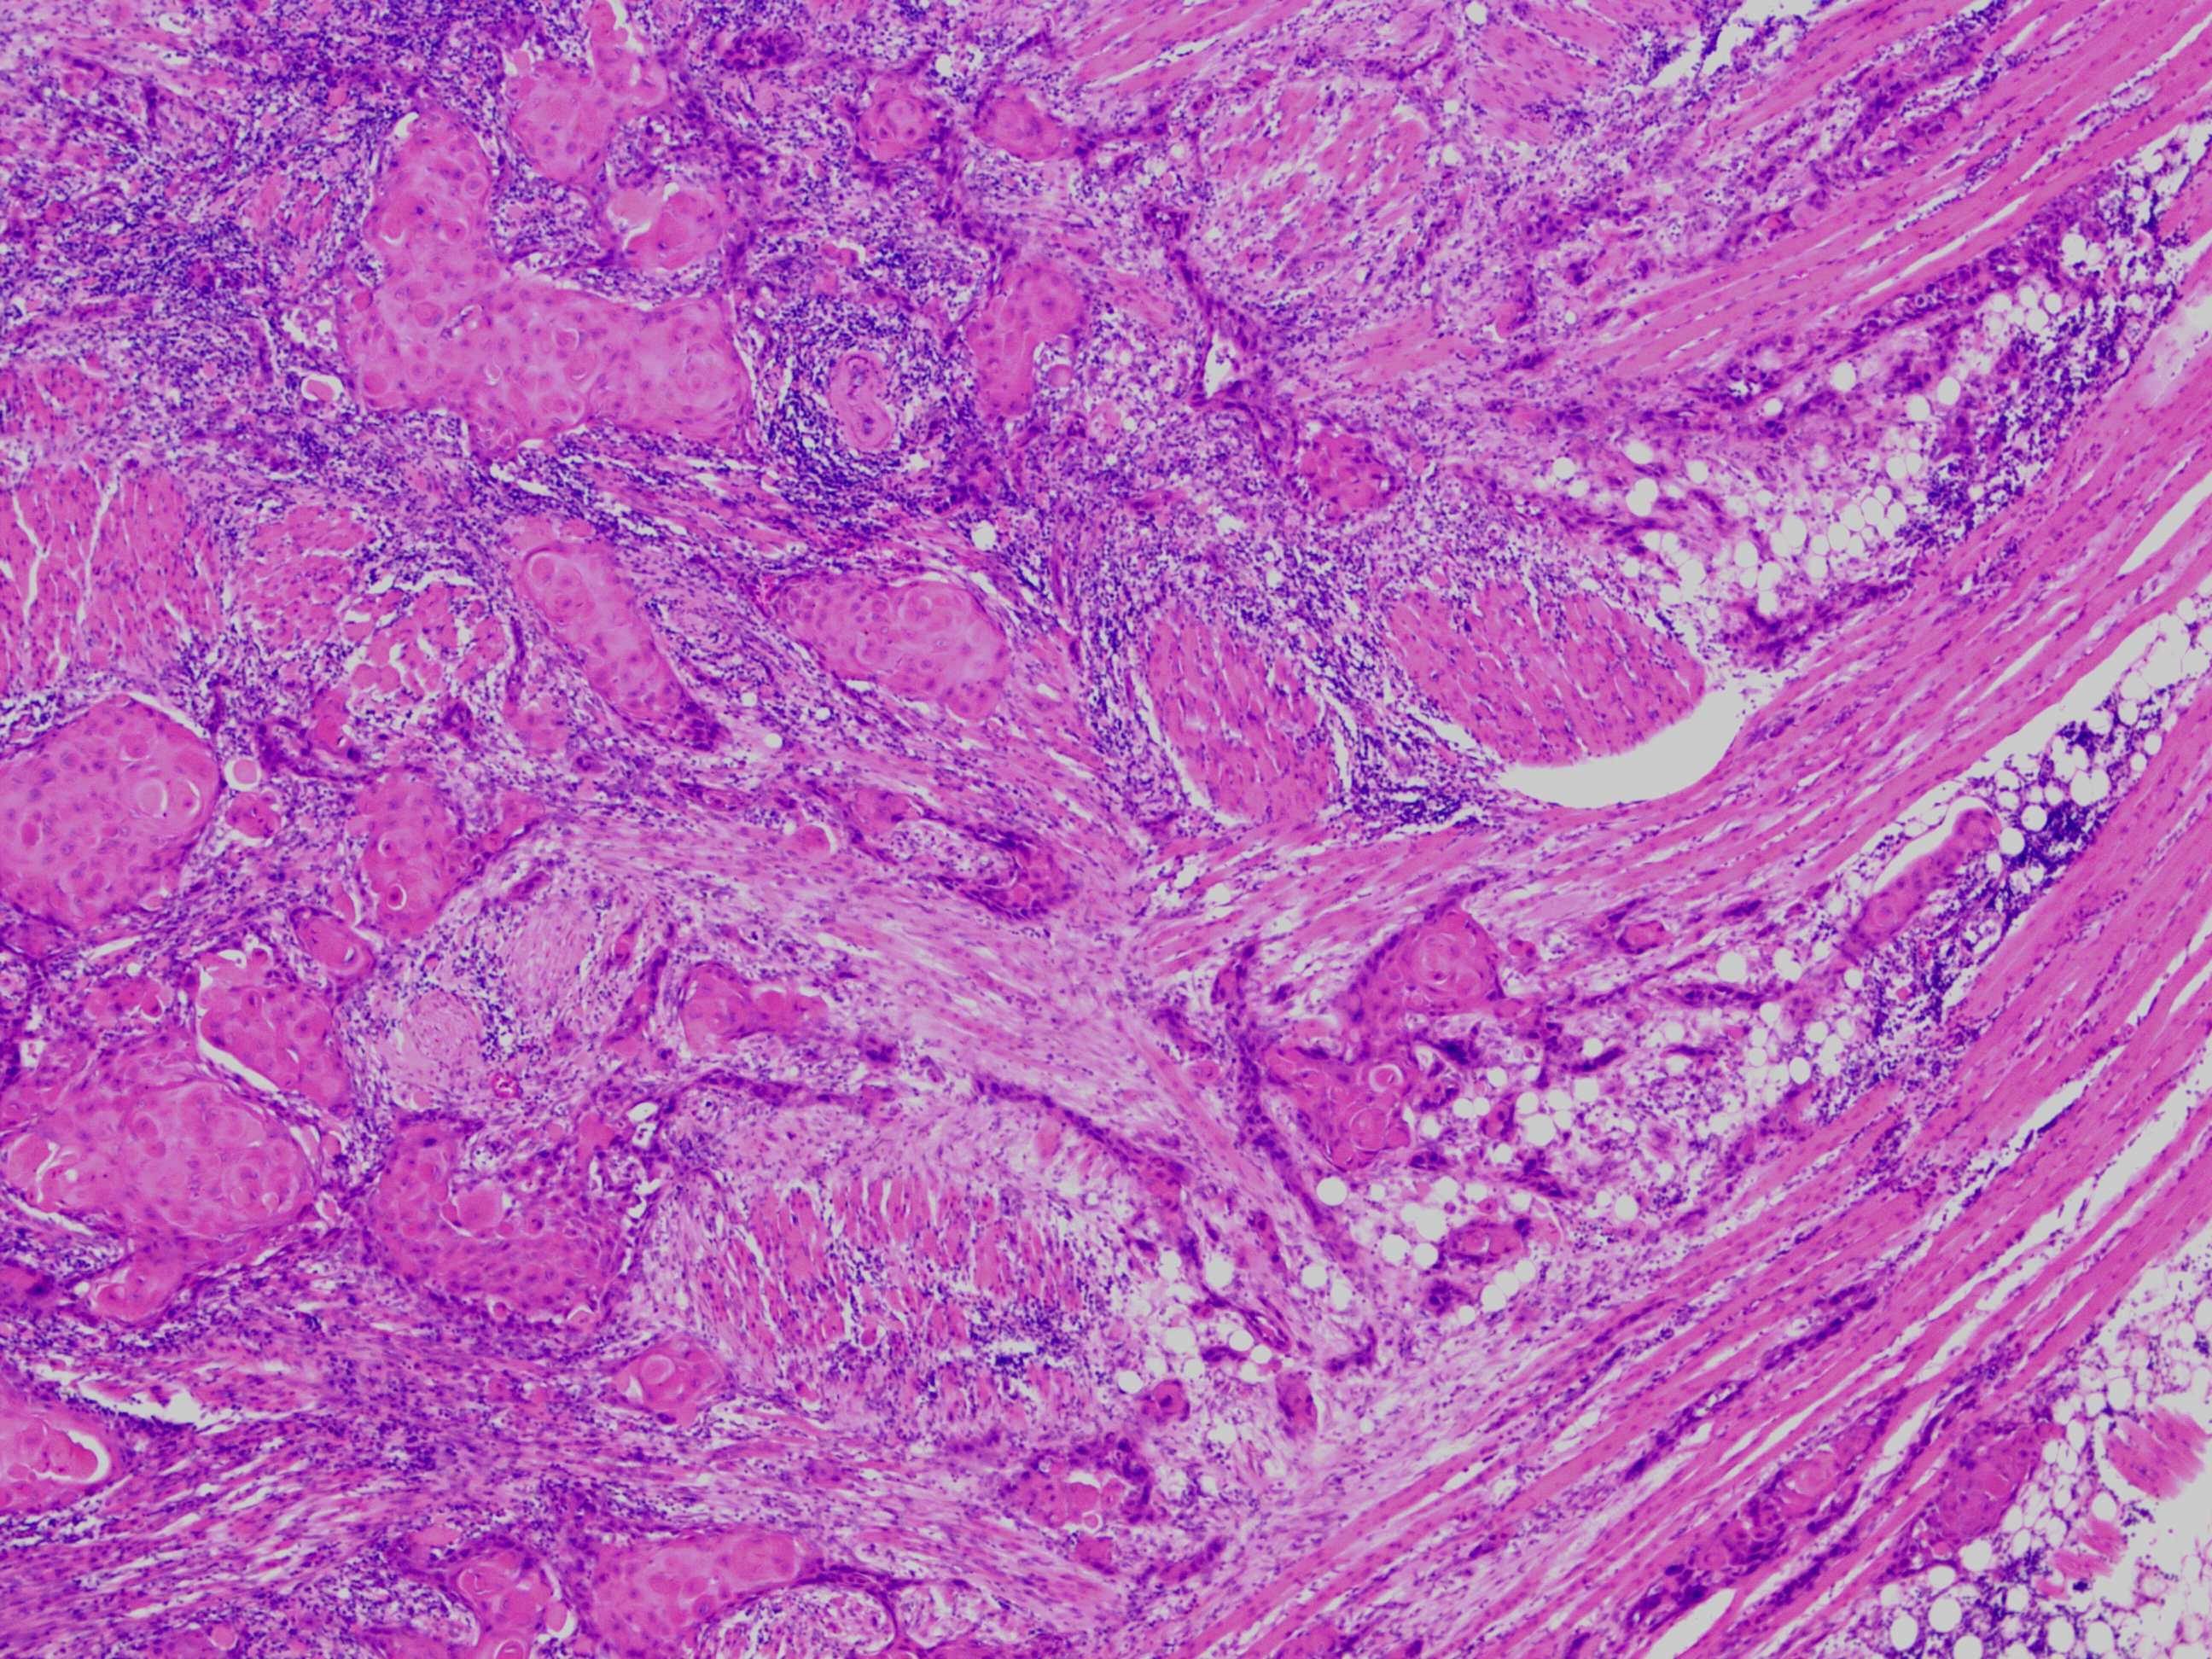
View 1: 4x objective.
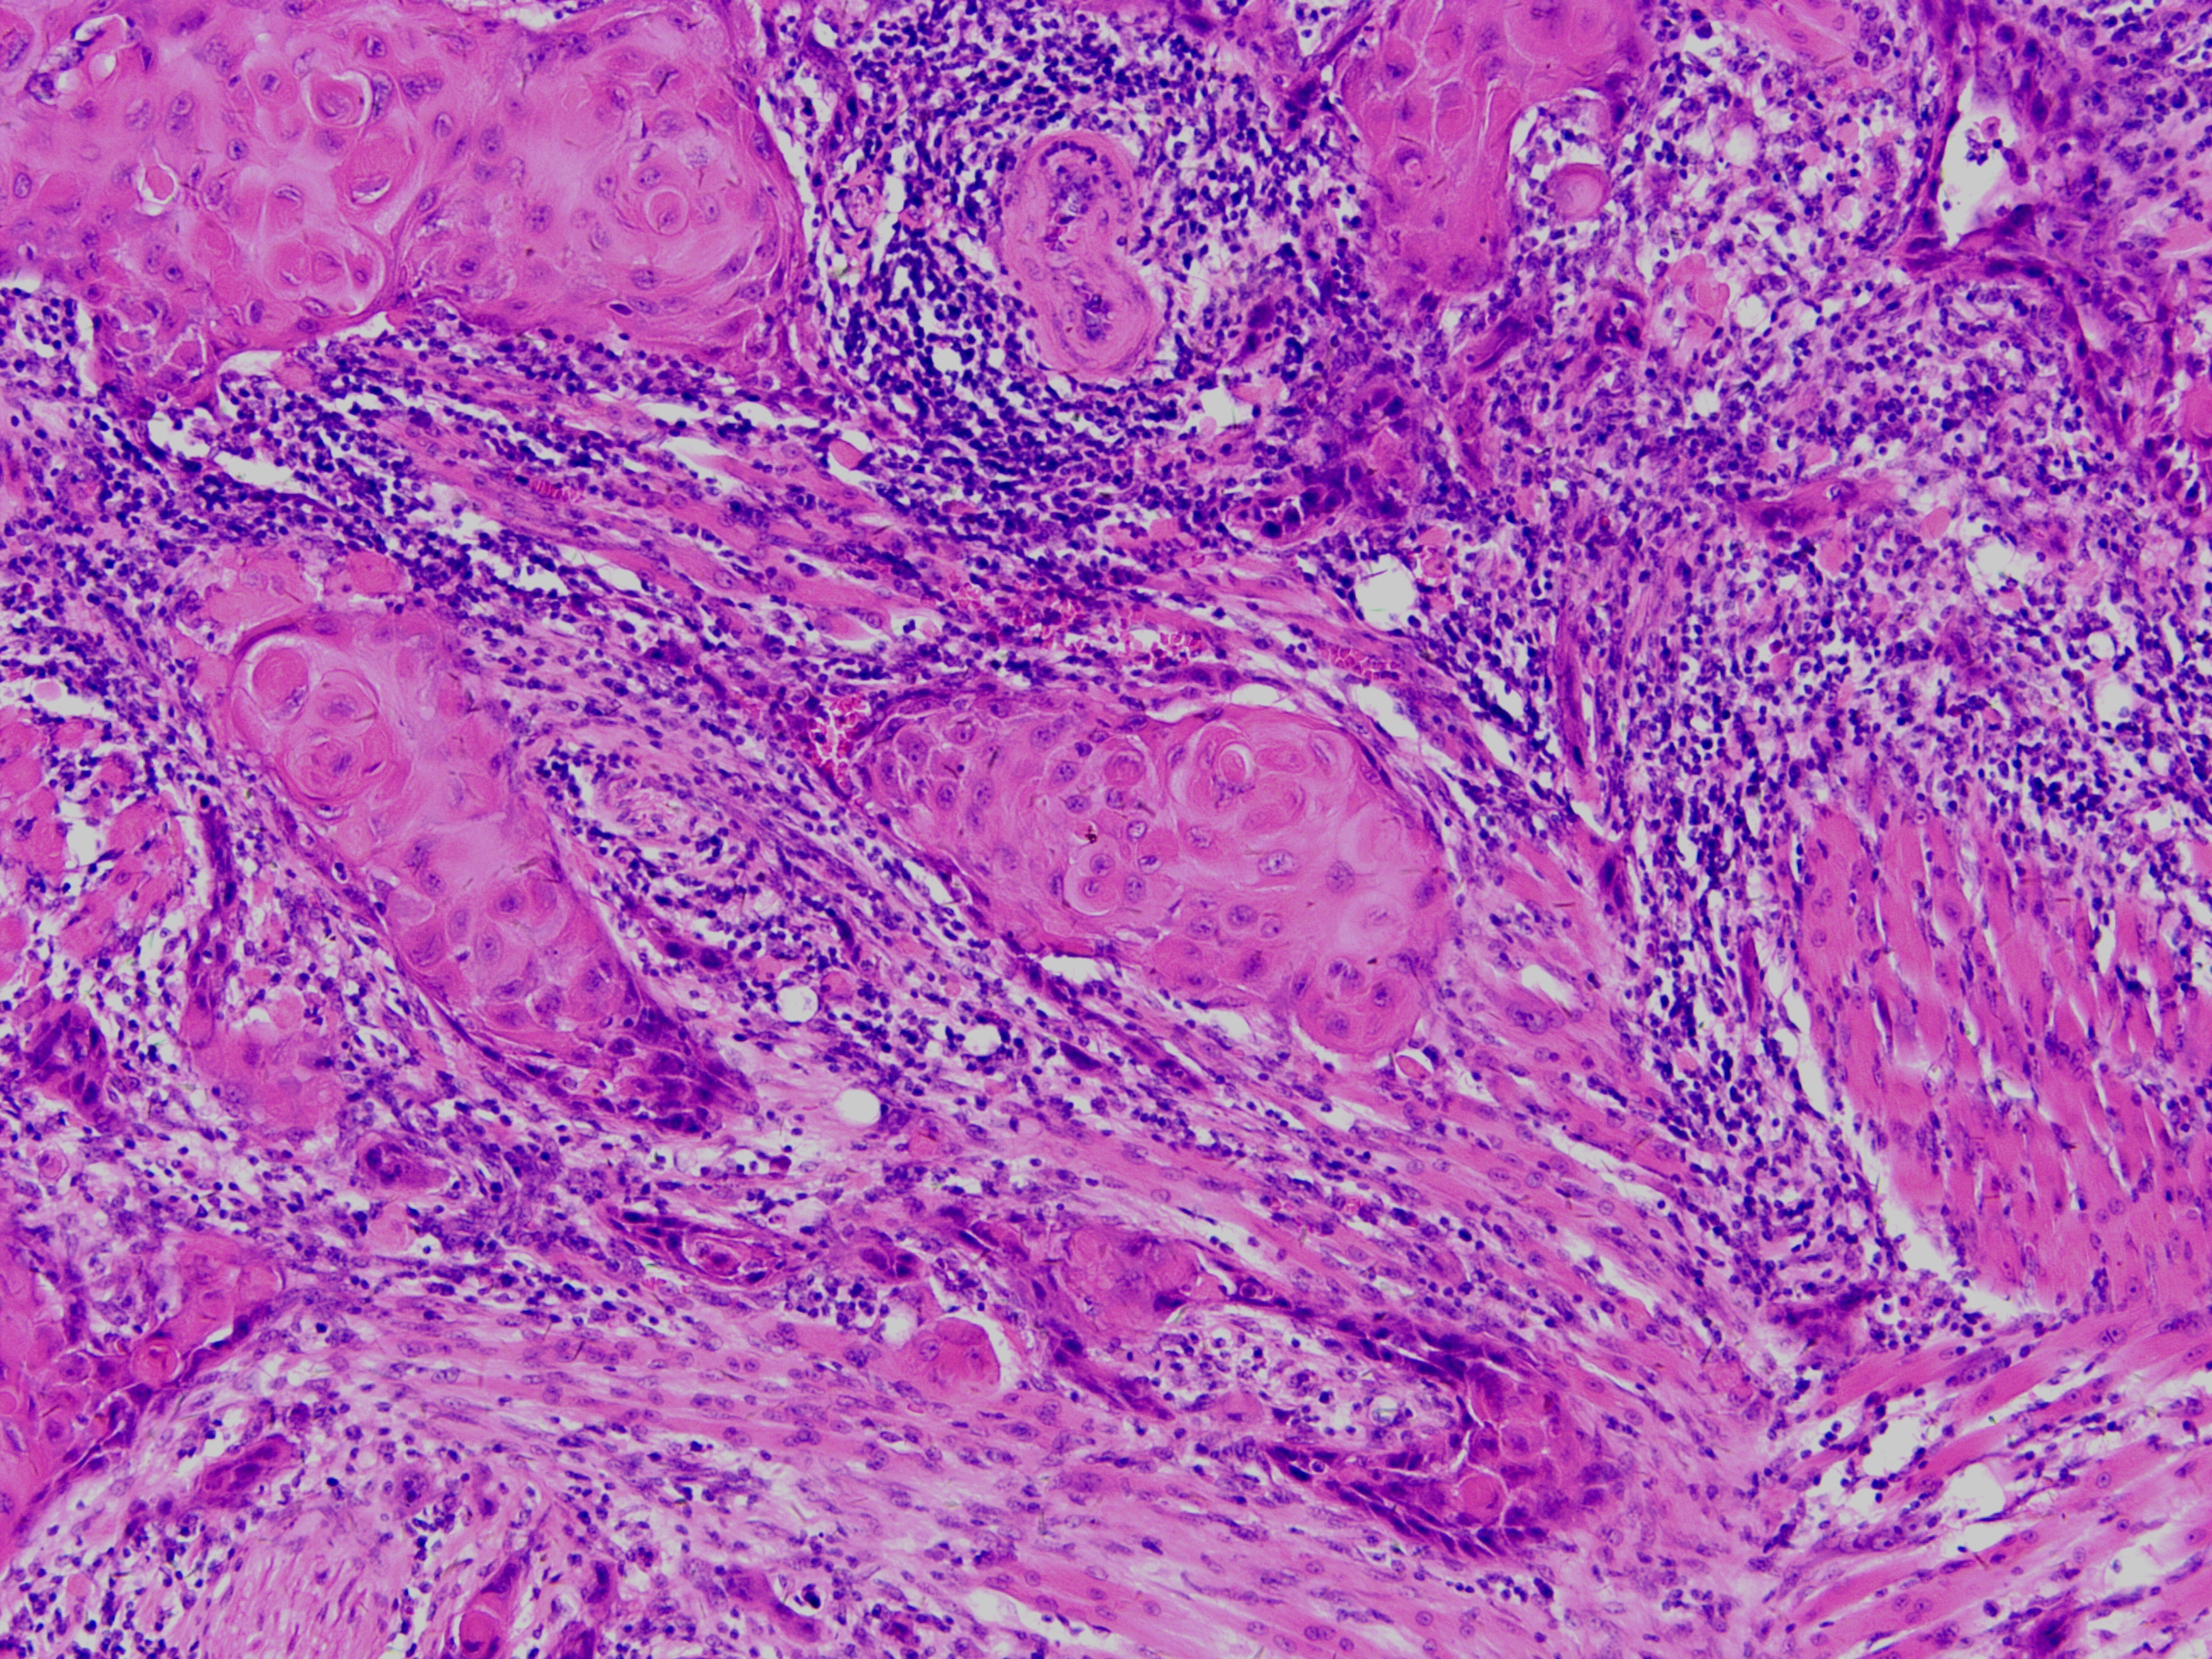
View 2: 10x objective.
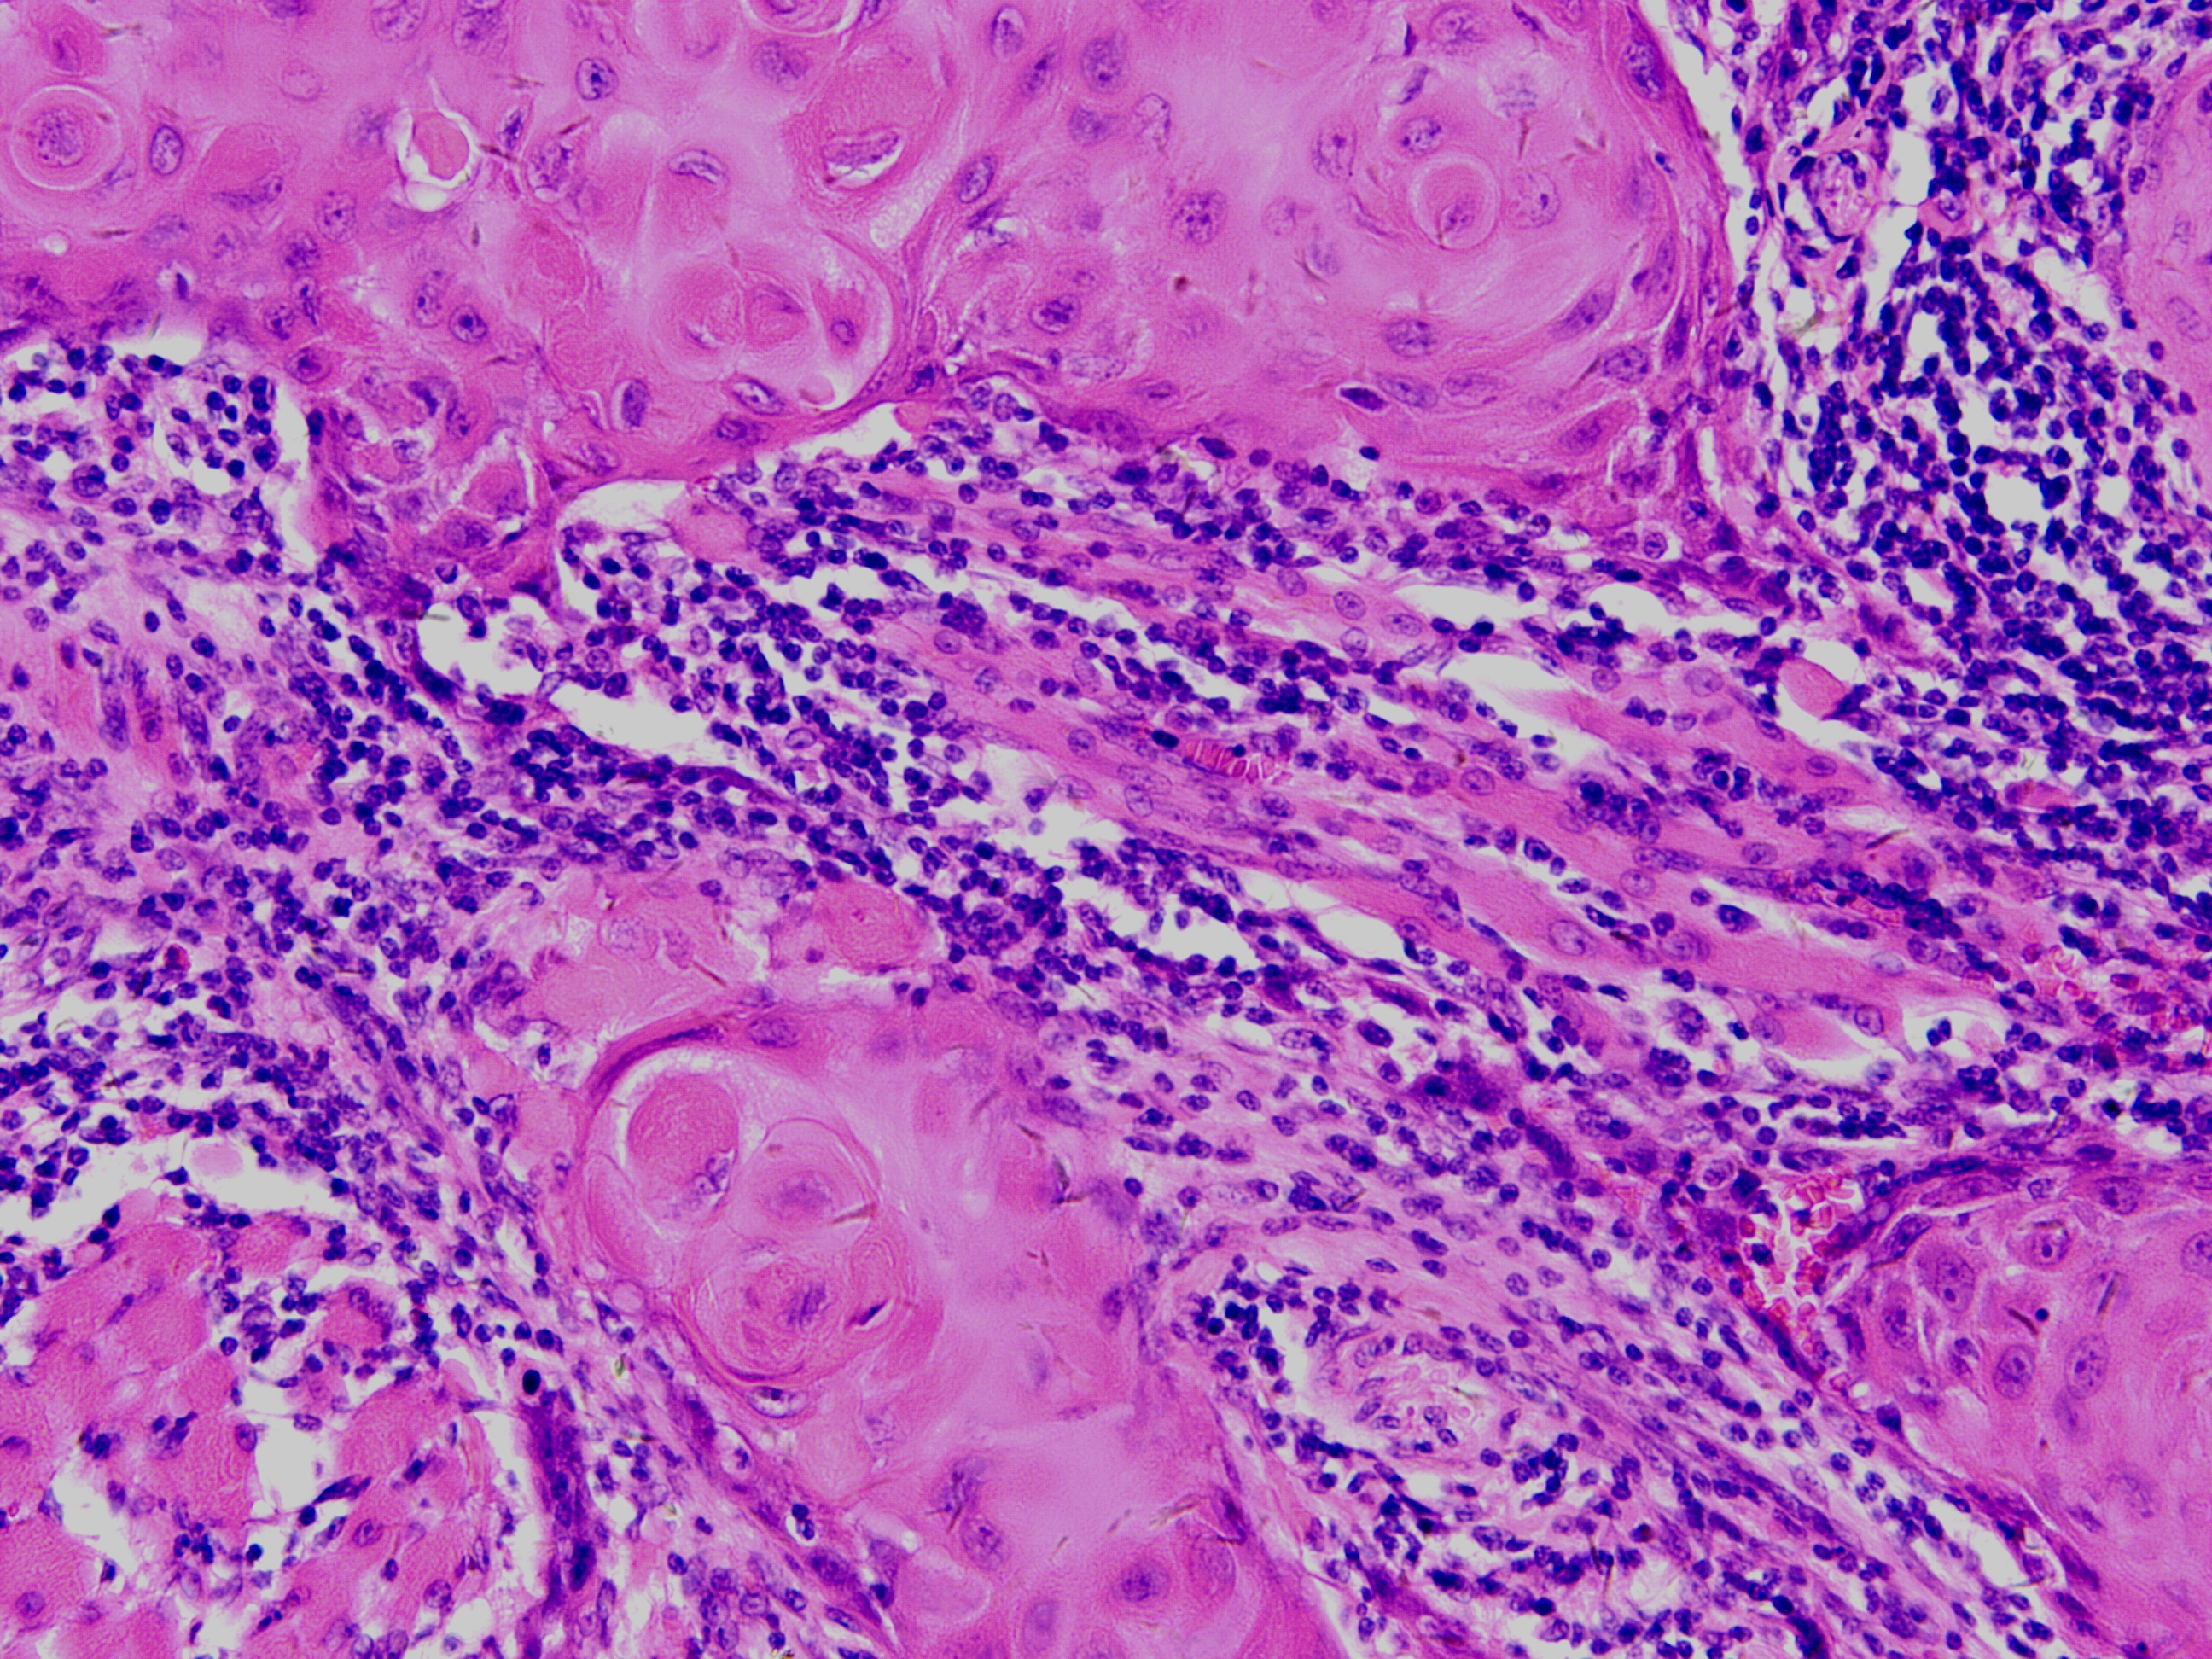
View 3: 20x objective.
Light microscopy, hematoxylin and eosin stain, tissue from the tongue. In view is the central part of the tumor.
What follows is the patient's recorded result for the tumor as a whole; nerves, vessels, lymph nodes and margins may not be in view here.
Pathology gave a diagnosis of squamous cell carcinoma. The patient's record lists metastasis to head and neck lymph nodes. The record does not list vascular invasion or perineural invasion (PNI). The record gives the surgical margin as clear of tumor.